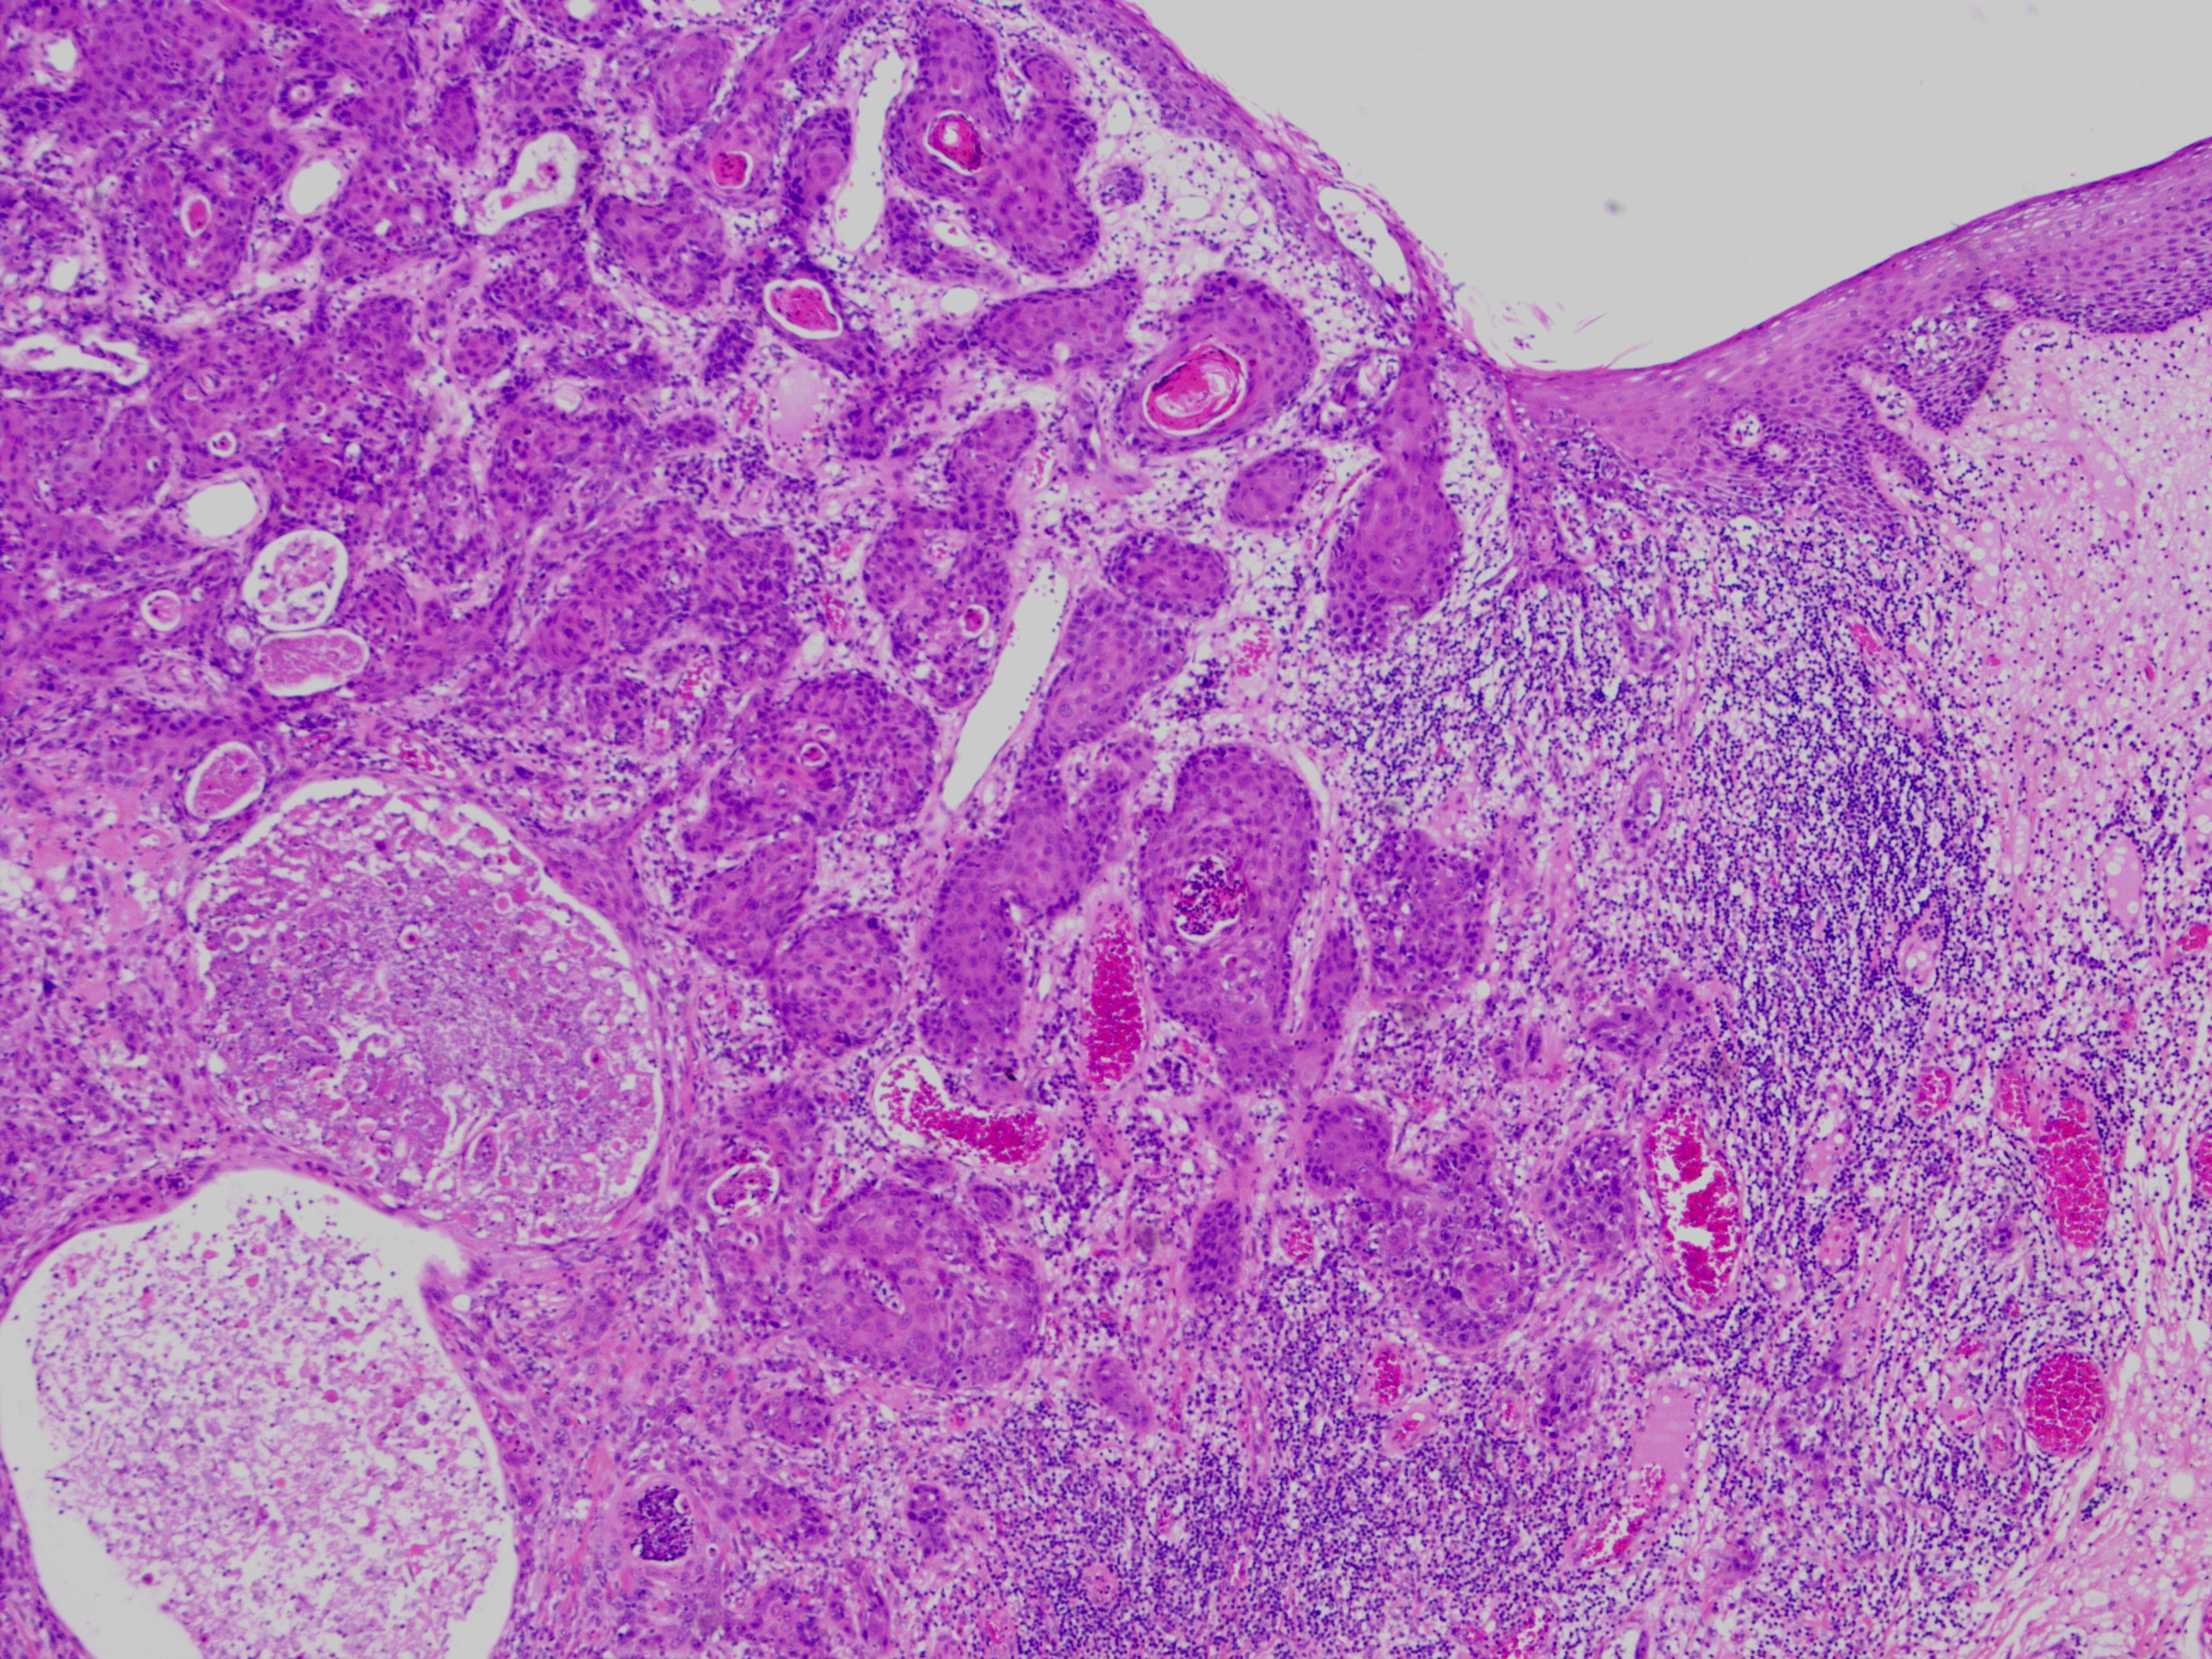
View 1: original magnification ×40.
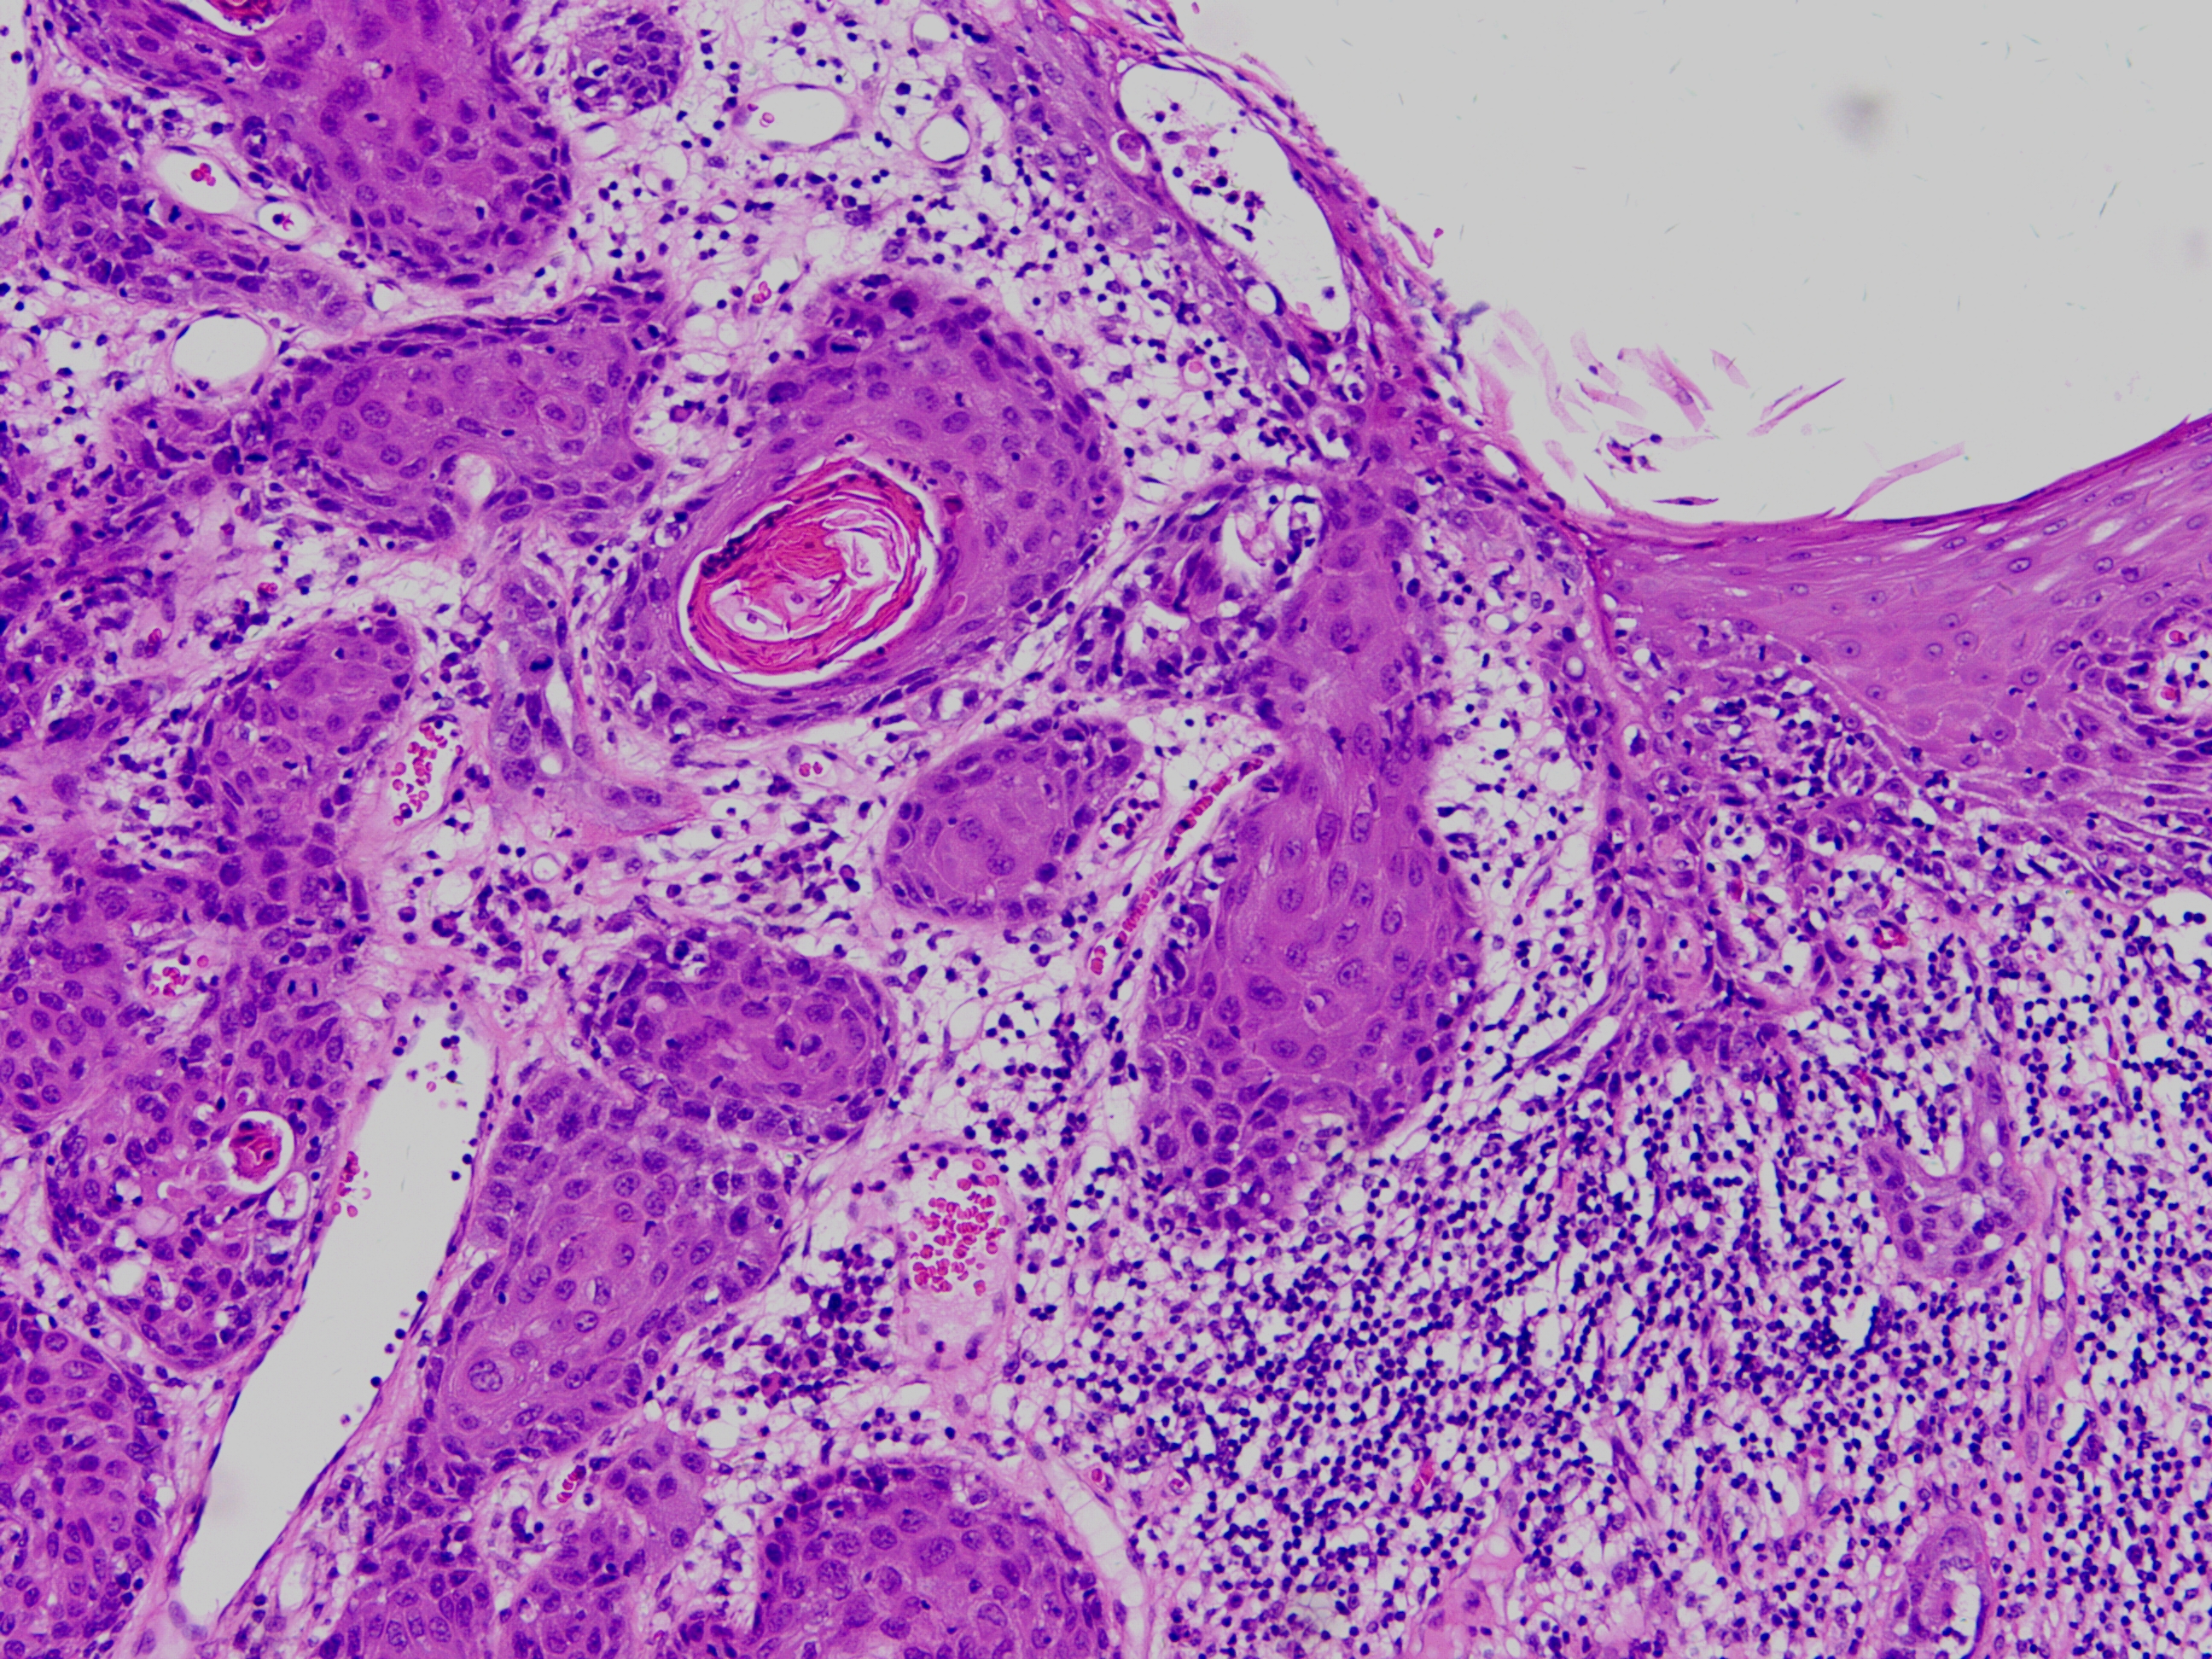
View 2: original magnification ×100.
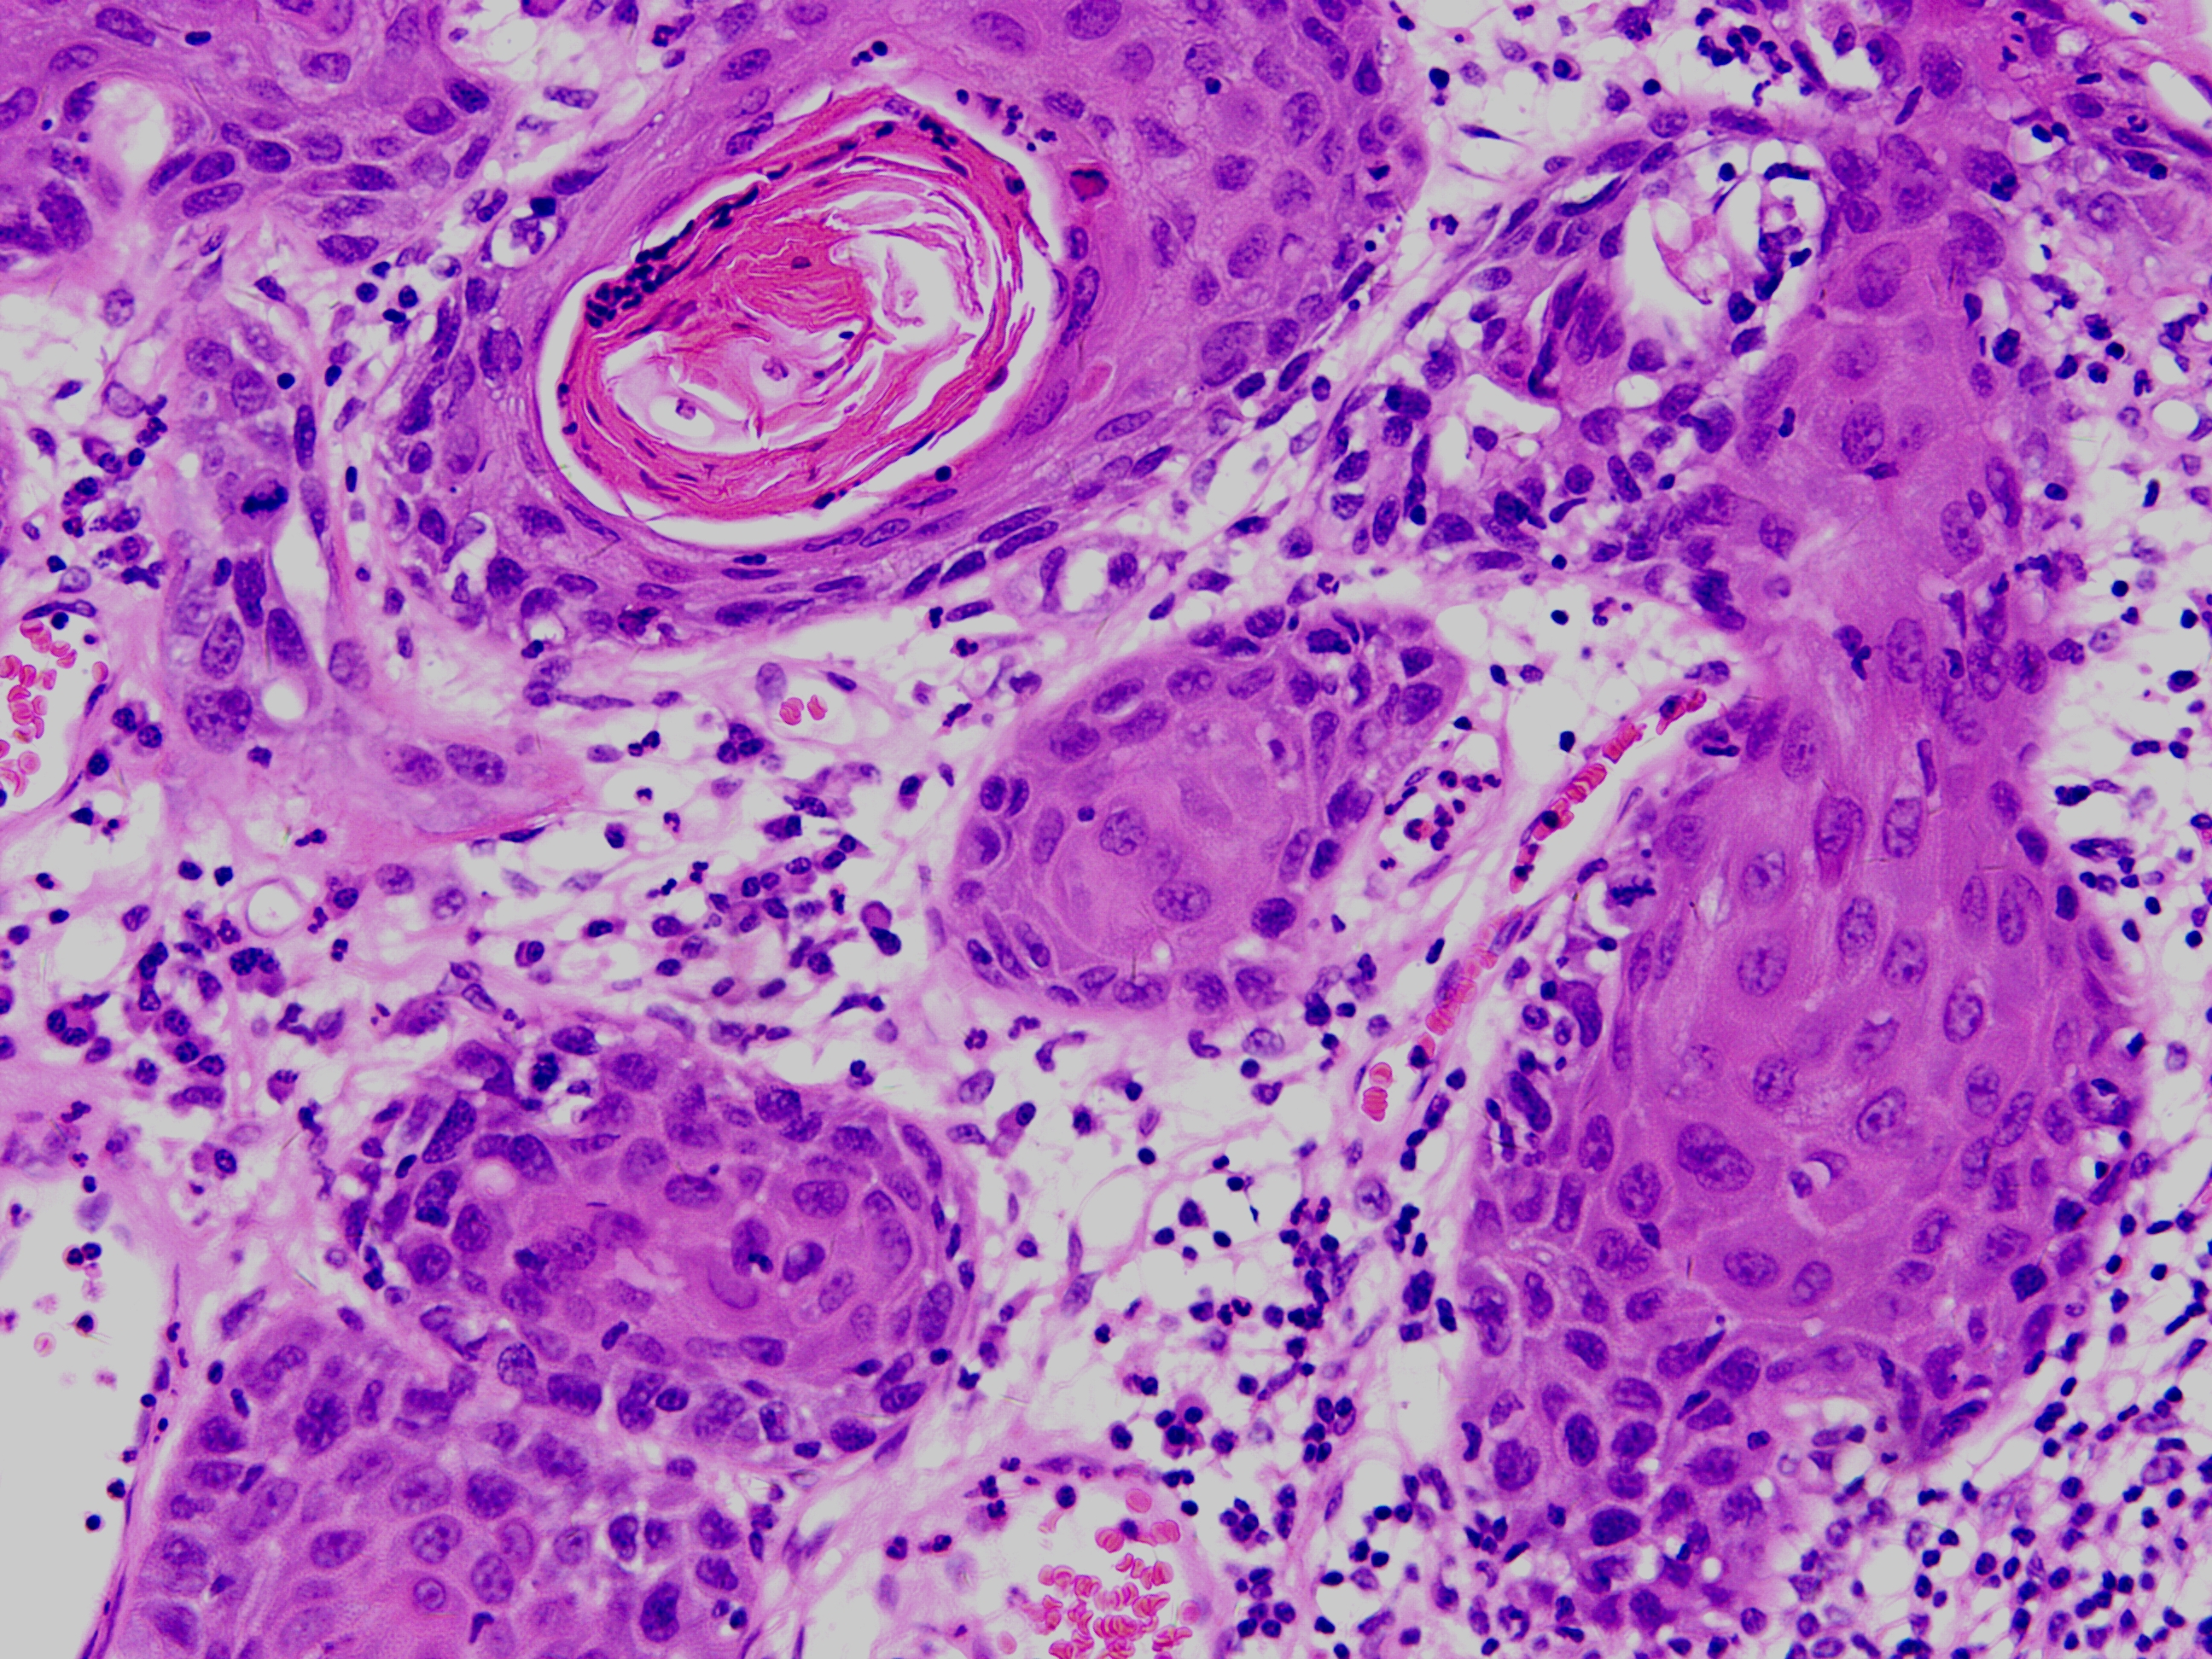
View 3: original magnification ×200.
Histology of a lesion of the buccal mucosa (H&E). The pathologist photographed the tumor.
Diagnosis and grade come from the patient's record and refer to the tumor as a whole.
The diagnosis is moderately differentiated squamous cell carcinoma (G2).